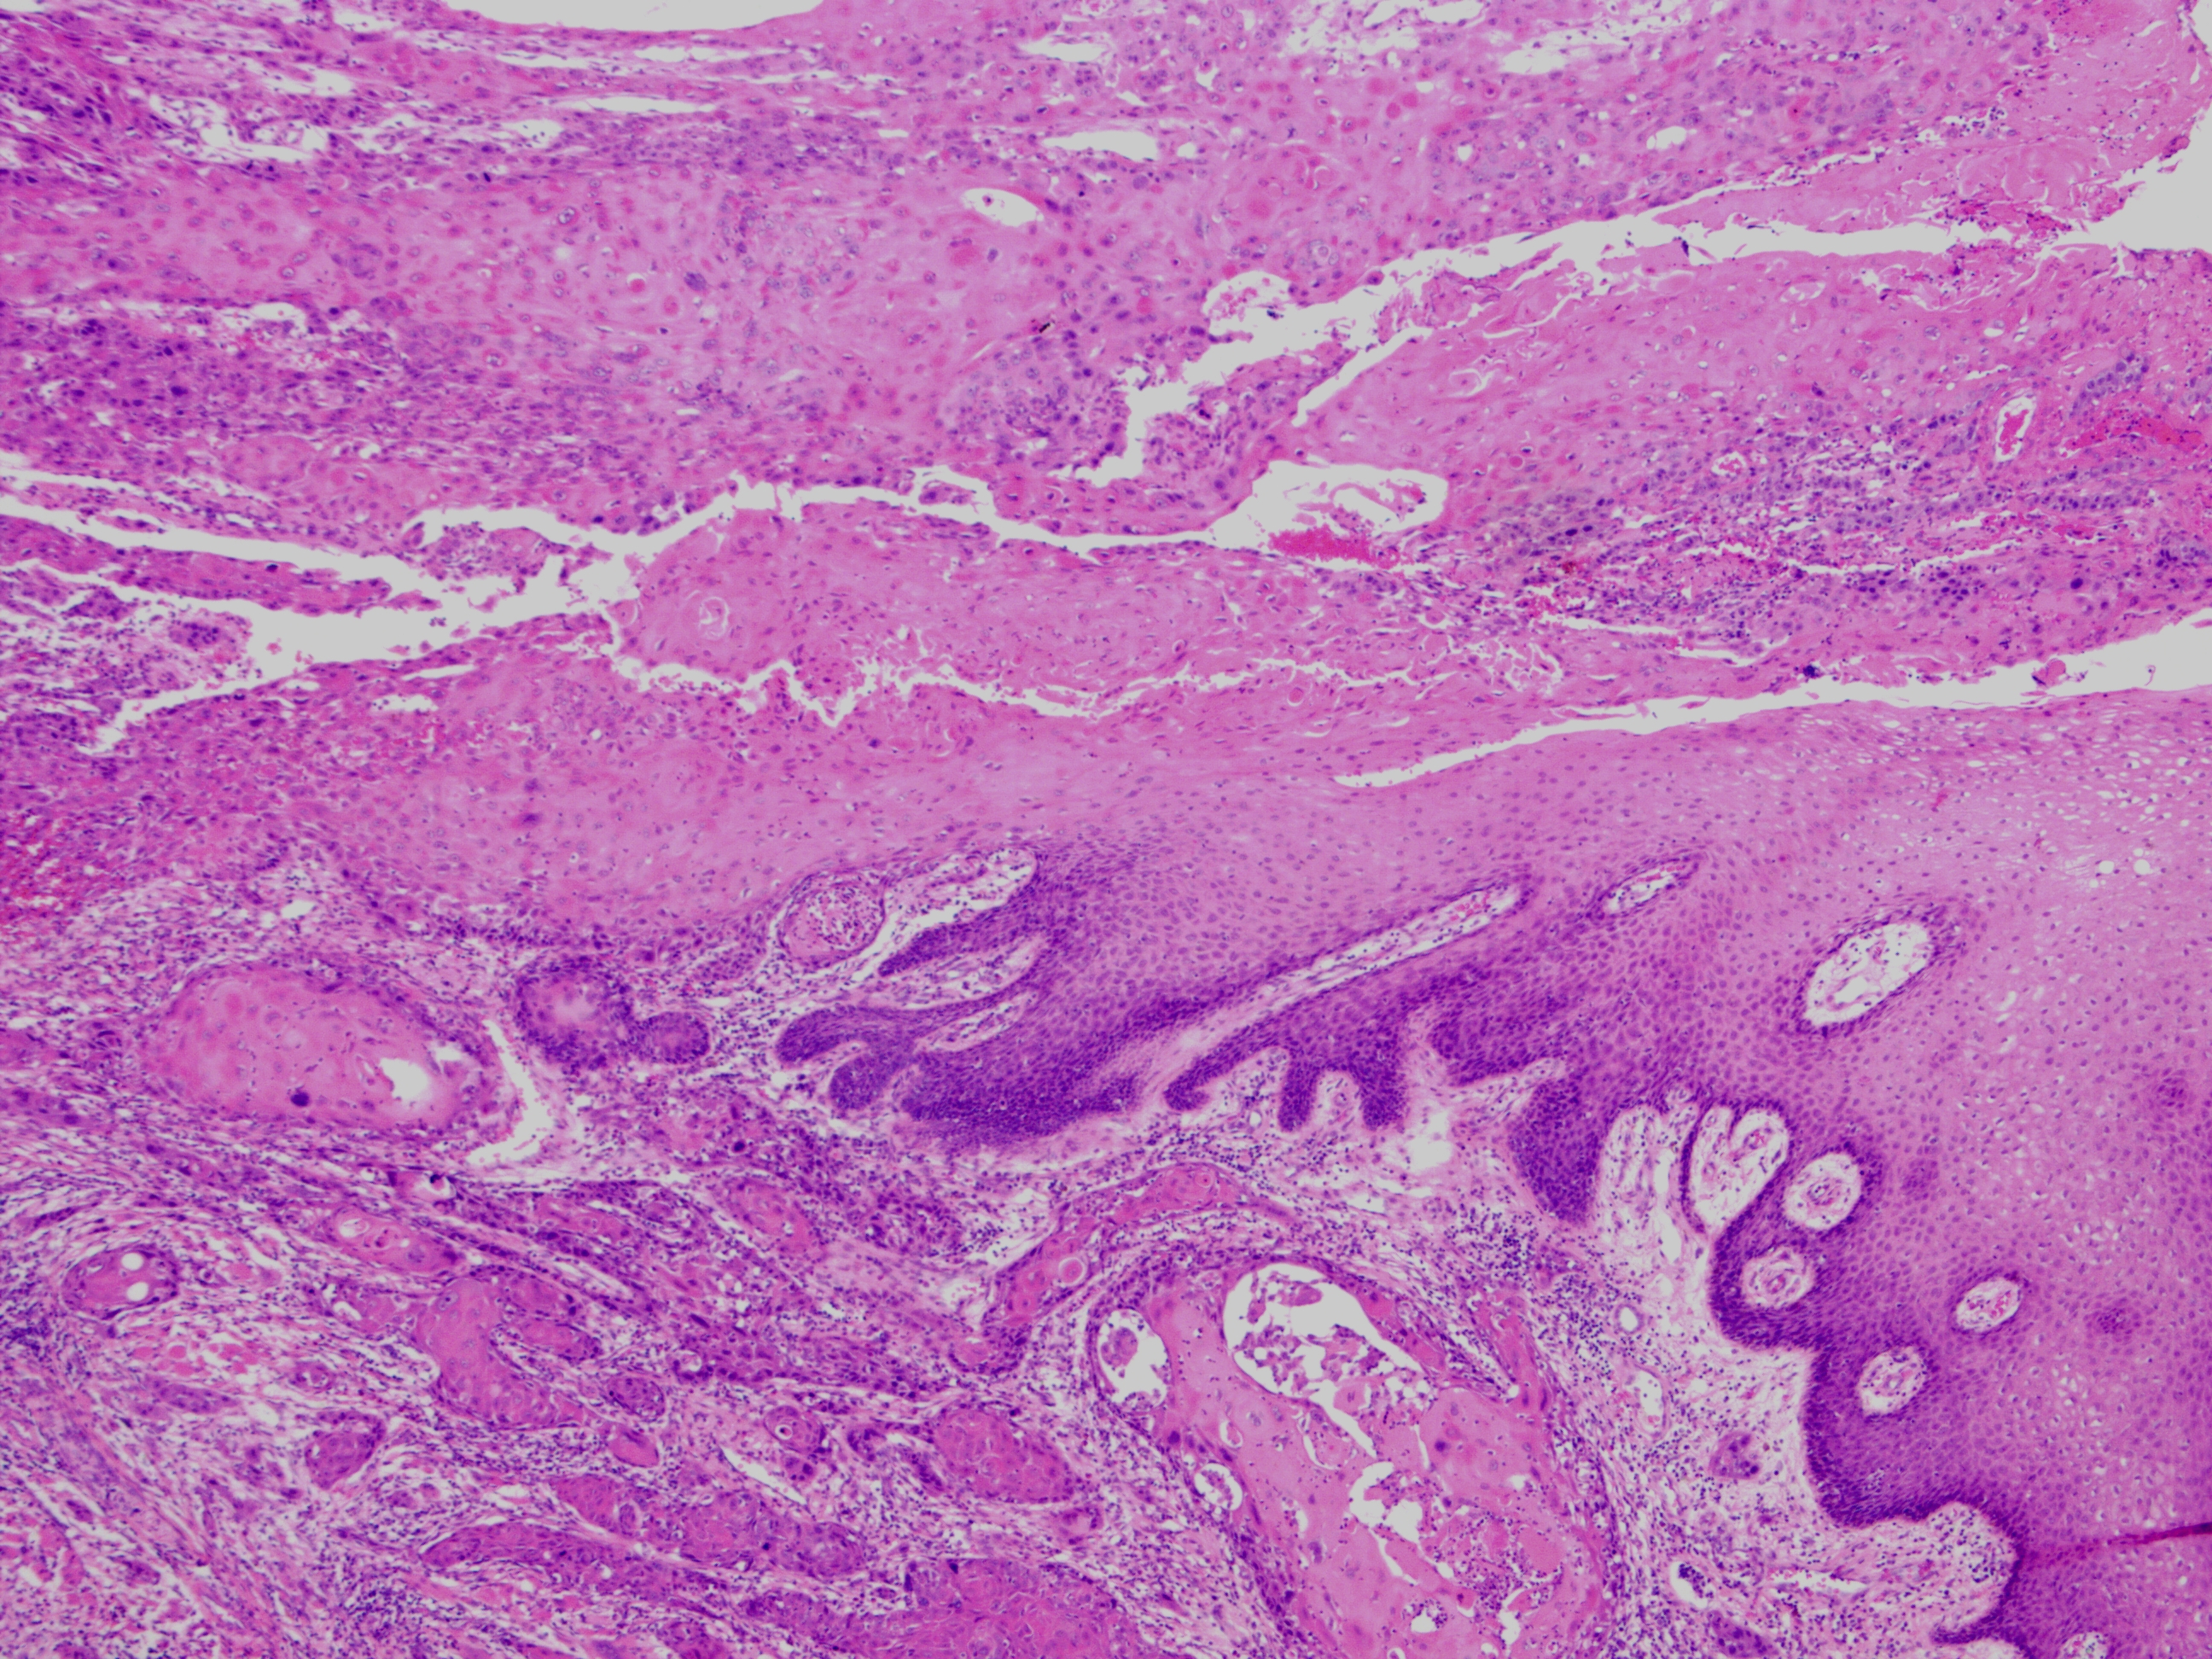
Image 1: H&E stain, 4x objective.
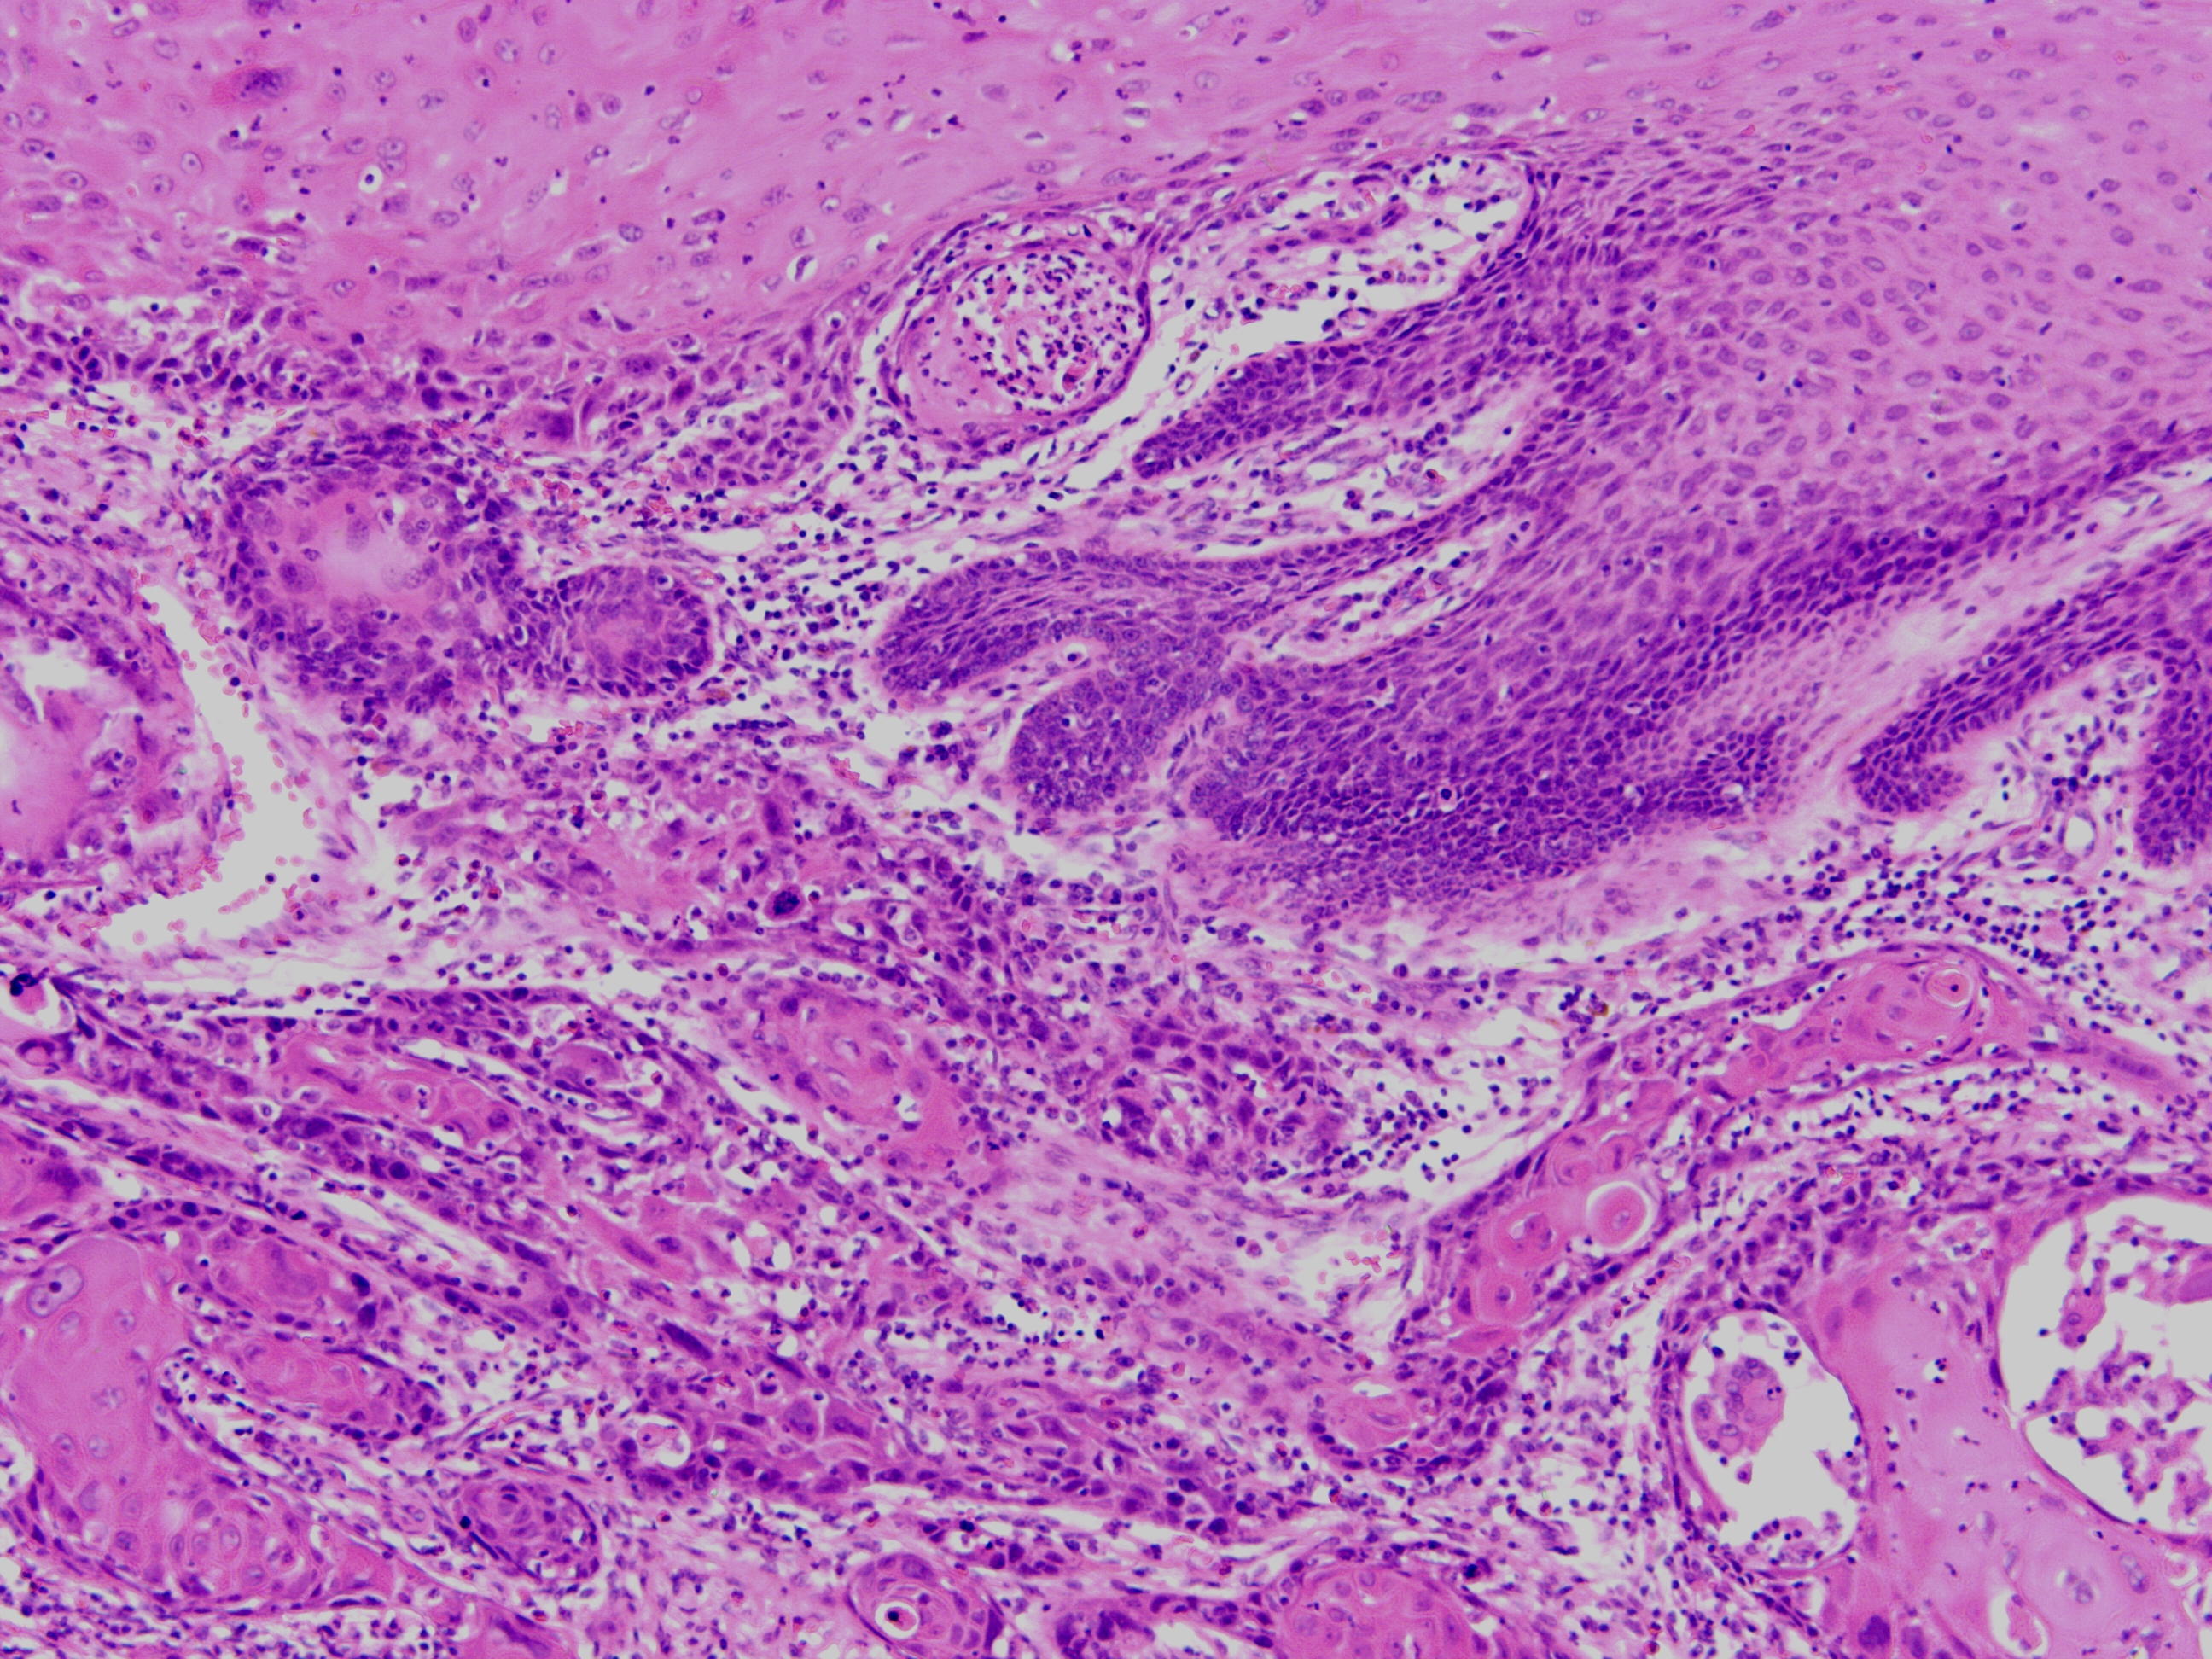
Image 2: H&E stain, 10x objective.
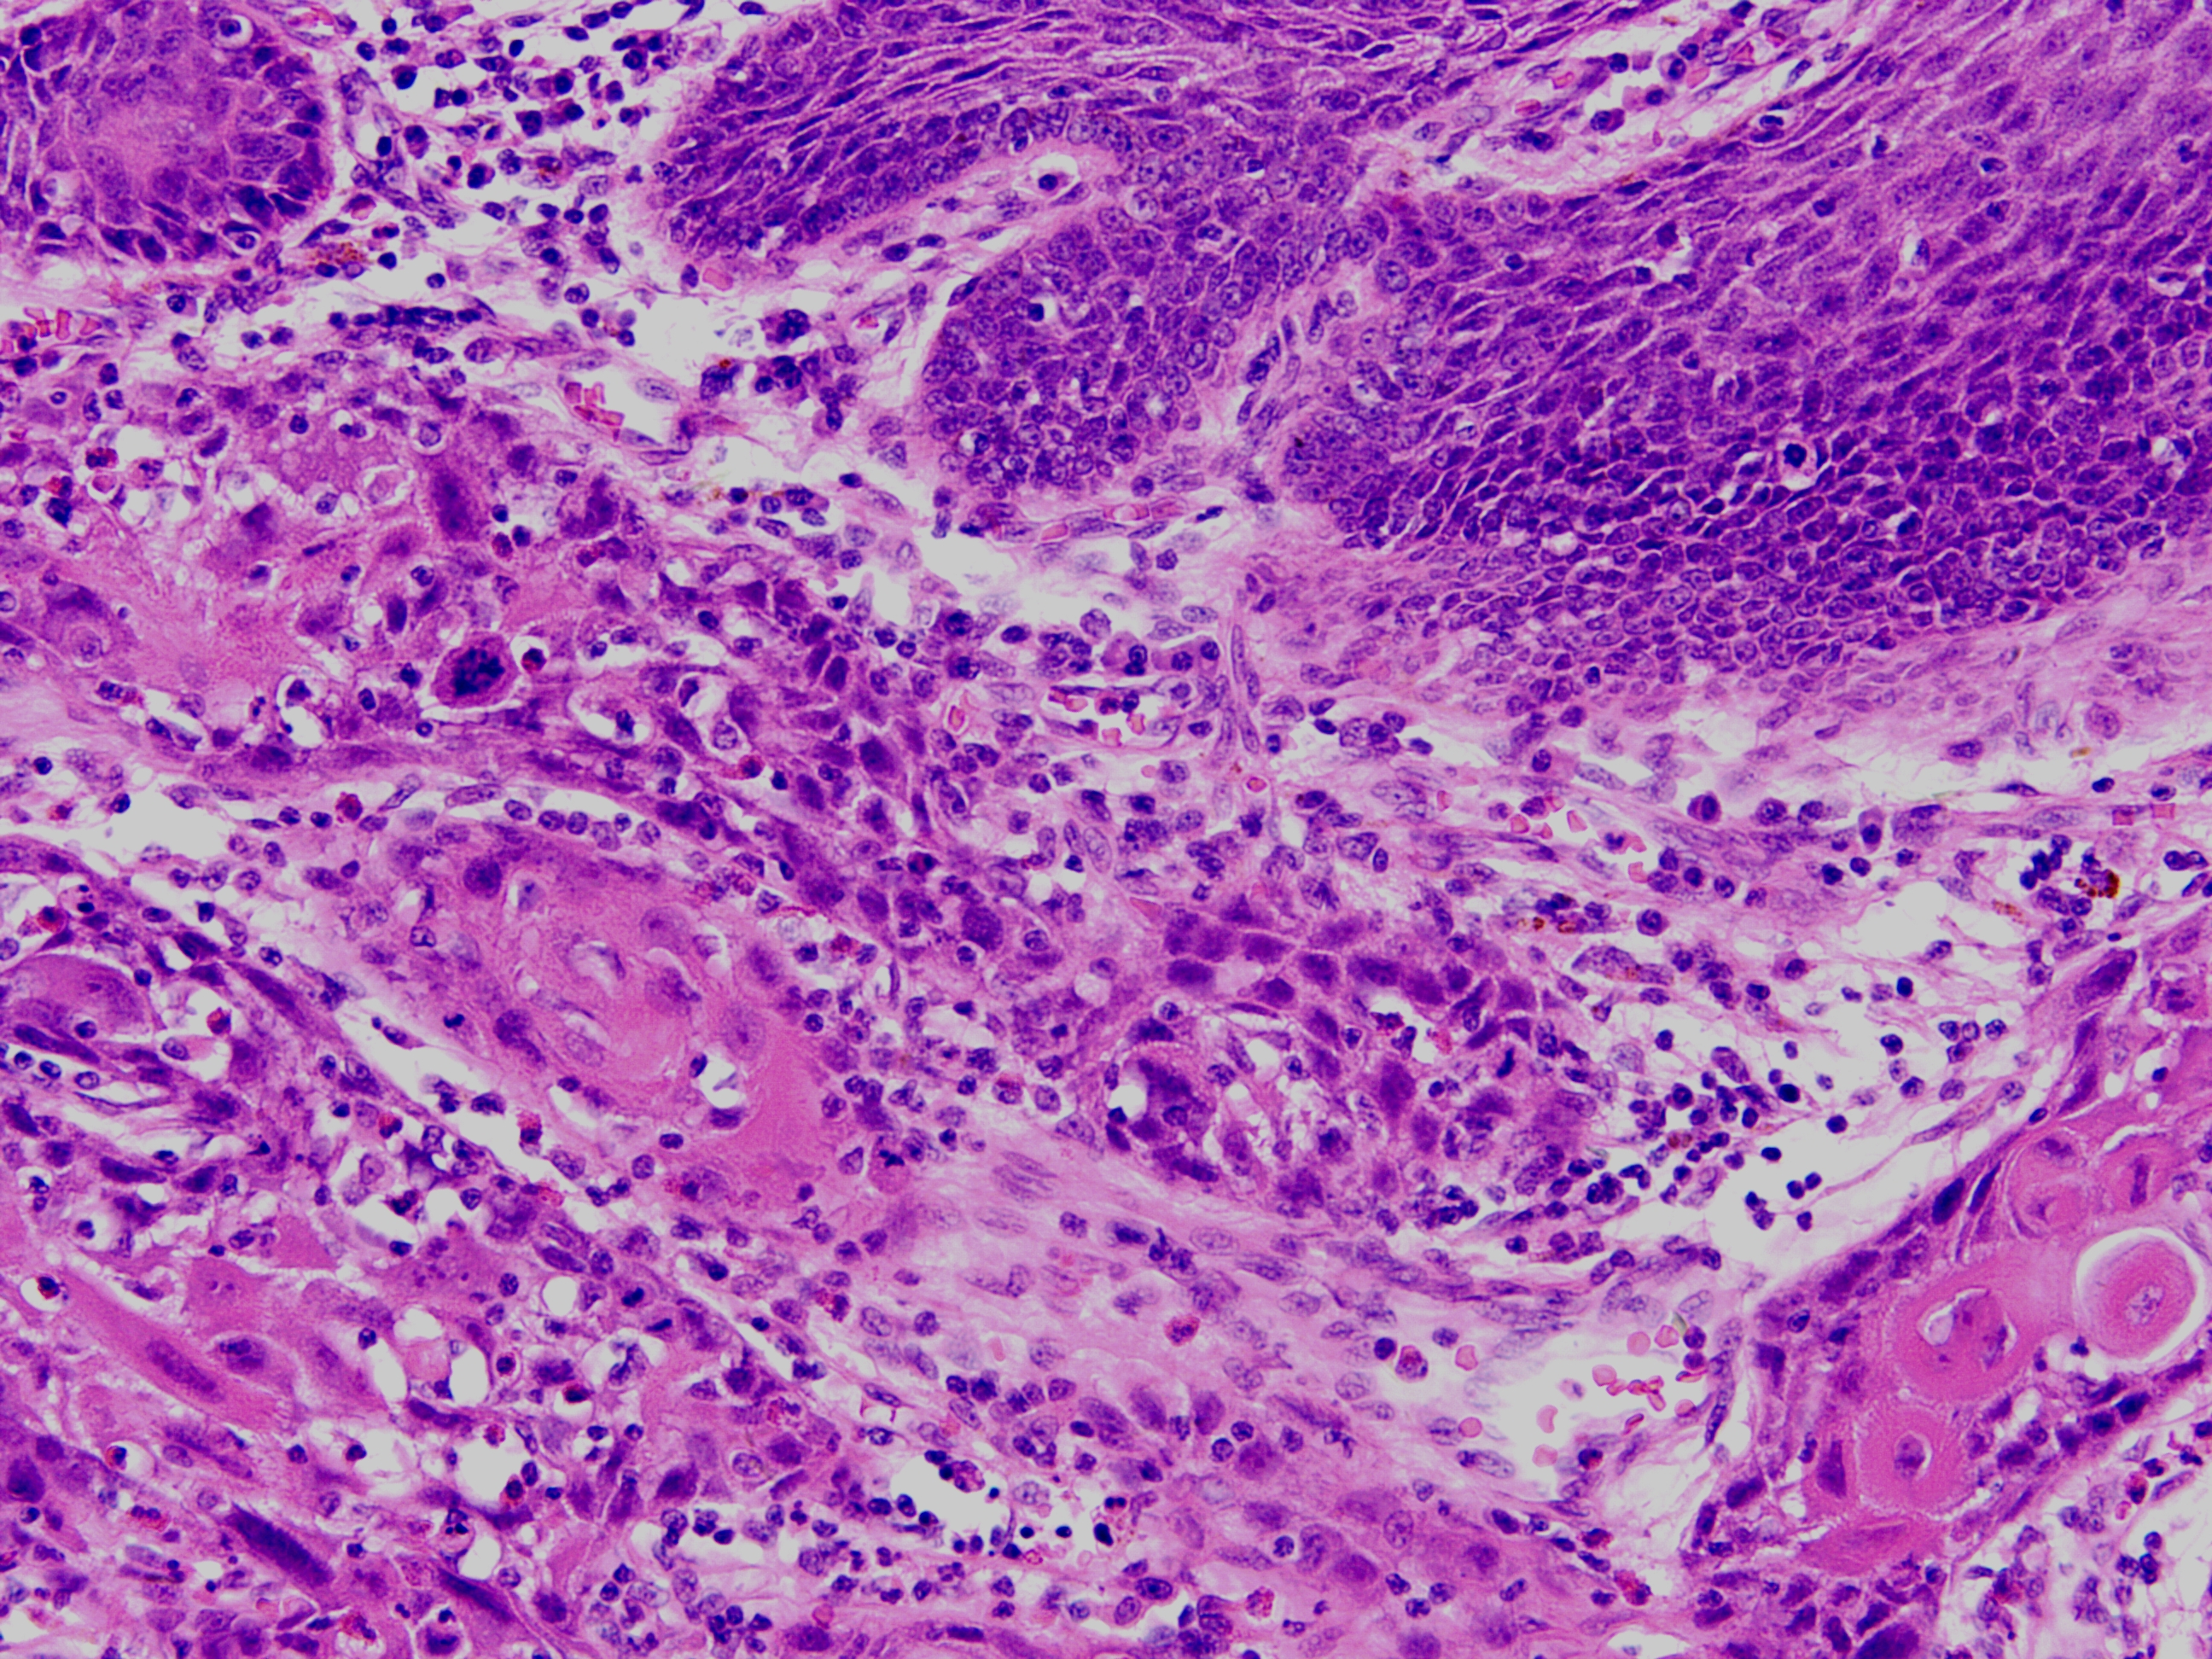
Image 3: H&E stain, 20x objective.
Formalin-fixed, paraffin-embedded tissue from the tongue, stained with H&E; three microscope photos from the tumor.
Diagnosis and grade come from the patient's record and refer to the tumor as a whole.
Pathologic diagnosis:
Moderately differentiated squamous cell carcinoma of the tongue.